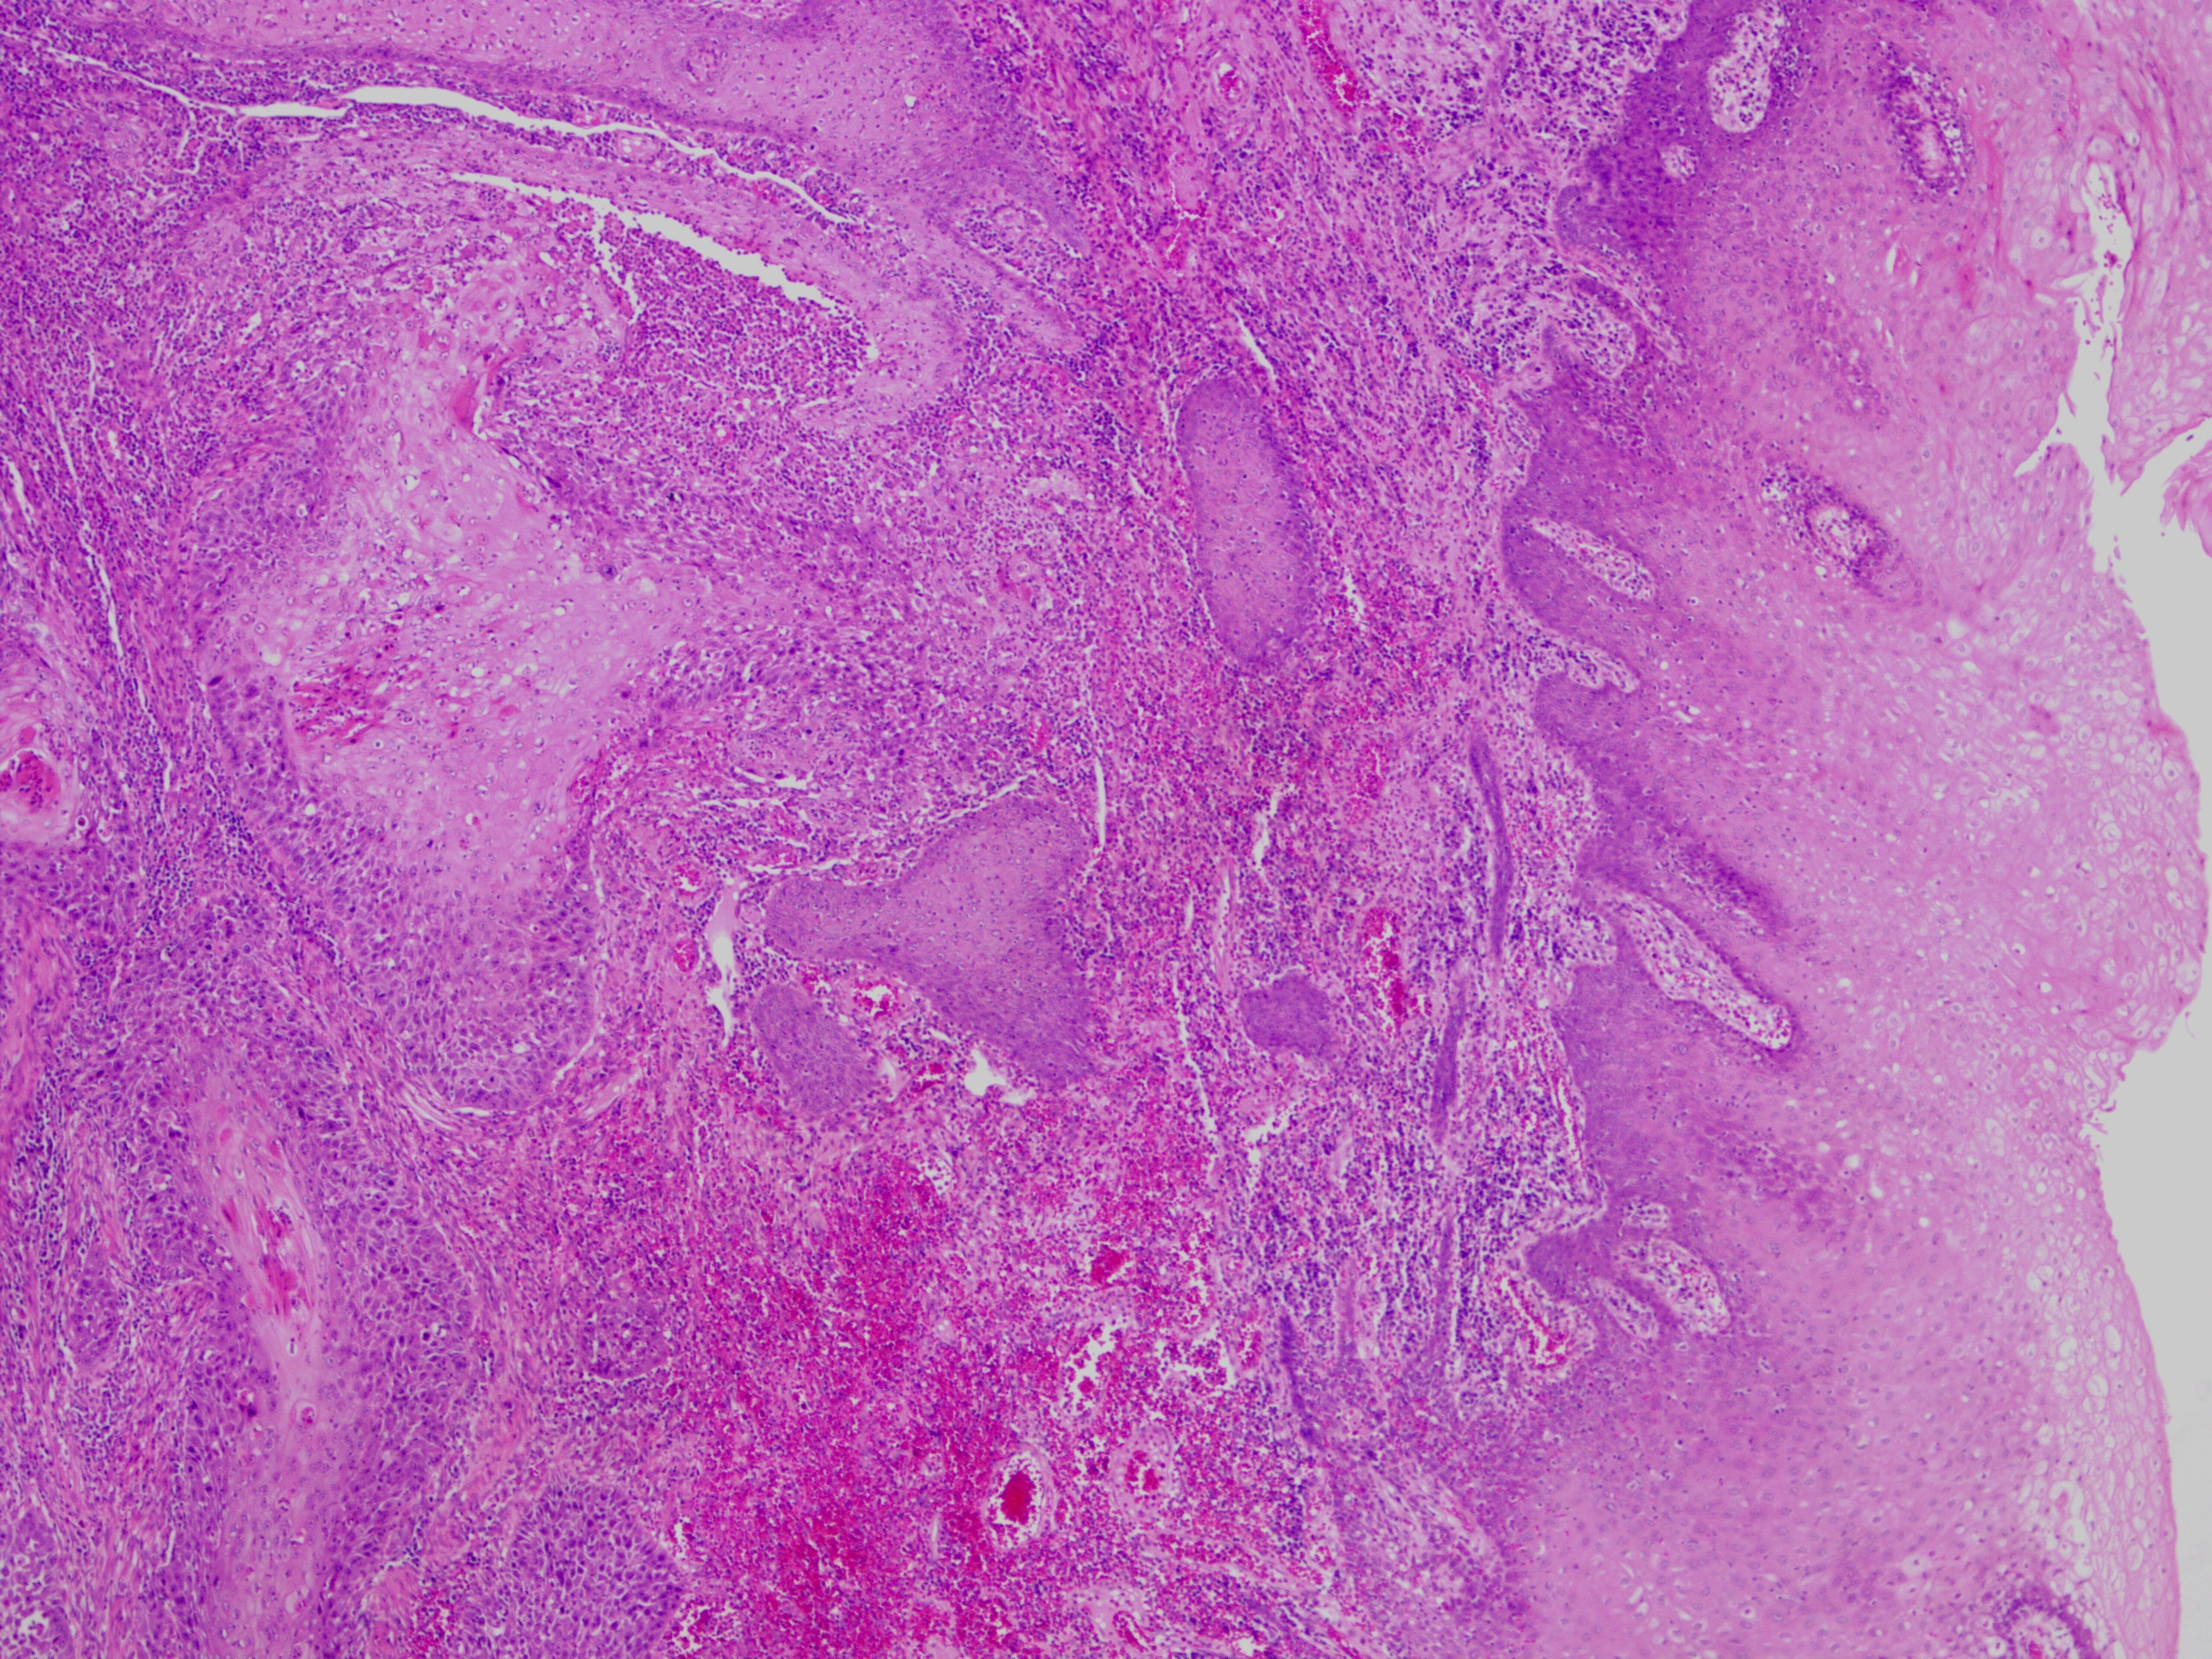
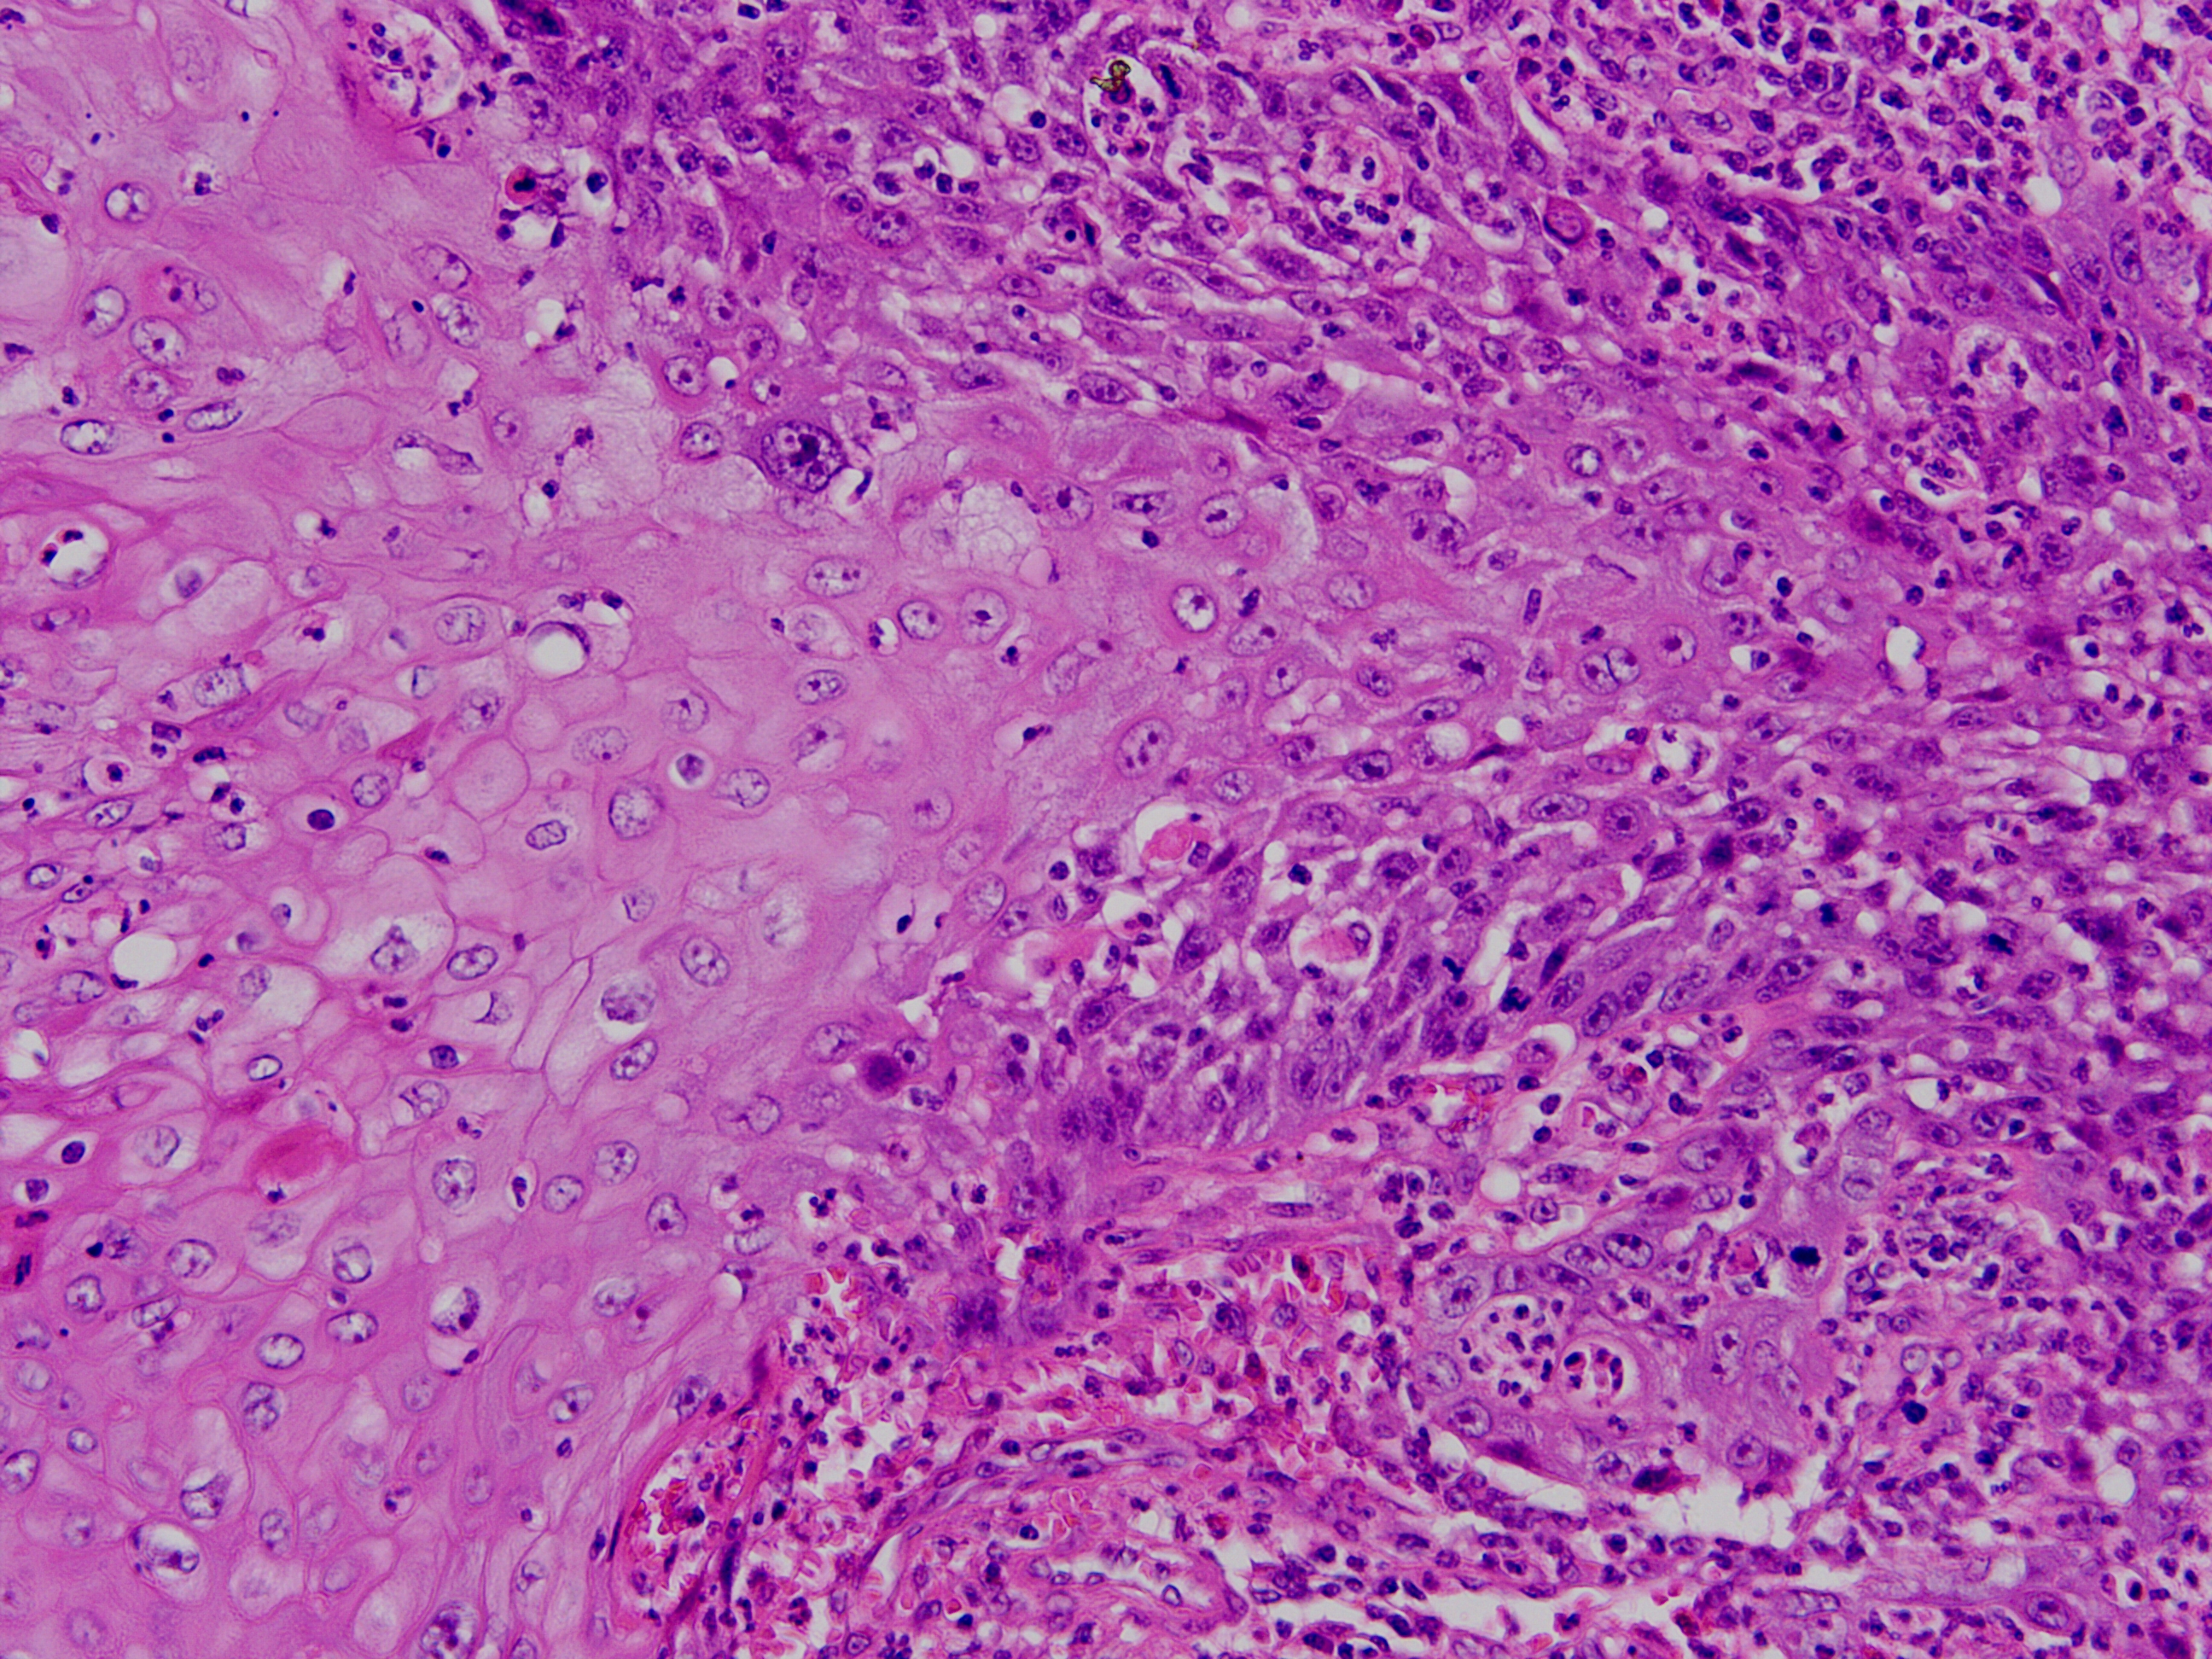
Paraffin section from the oropharynx or palate, H&E: two microscope photos from the lesion.
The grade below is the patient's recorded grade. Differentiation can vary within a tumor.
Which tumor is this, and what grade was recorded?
Moderately differentiated squamous cell carcinoma (G2).